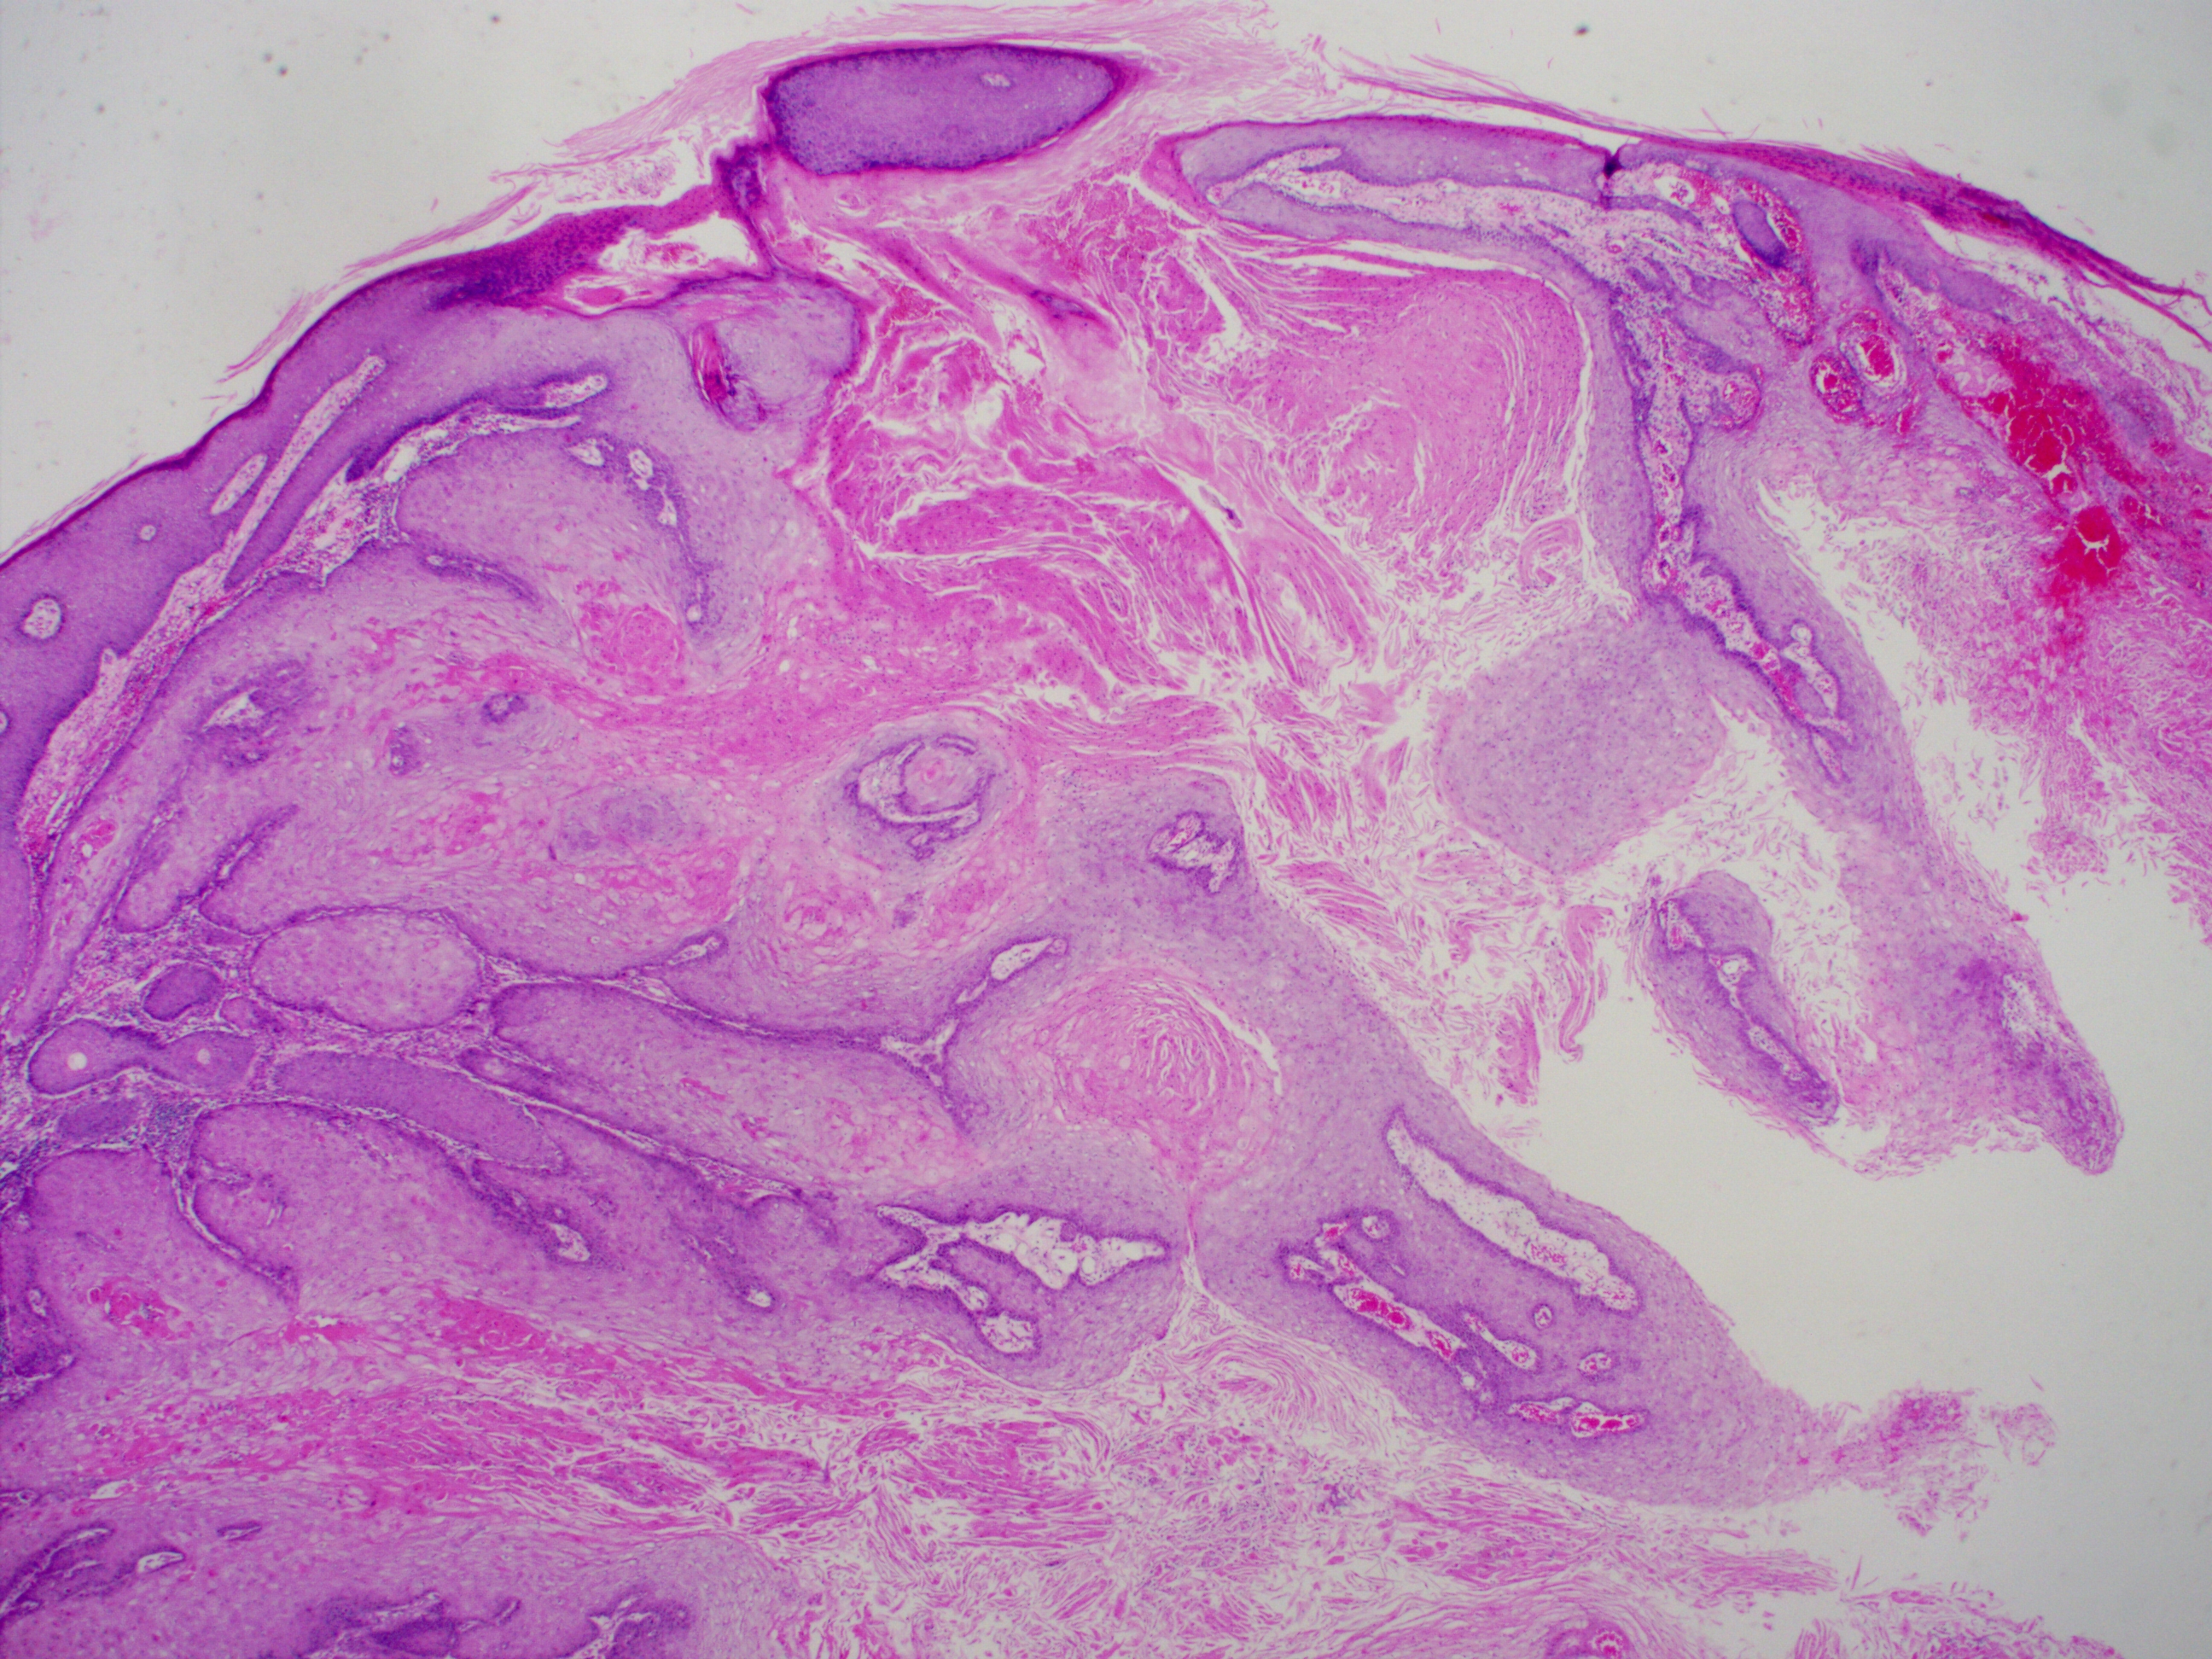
Image 1: H&E stain, original magnification ×20.
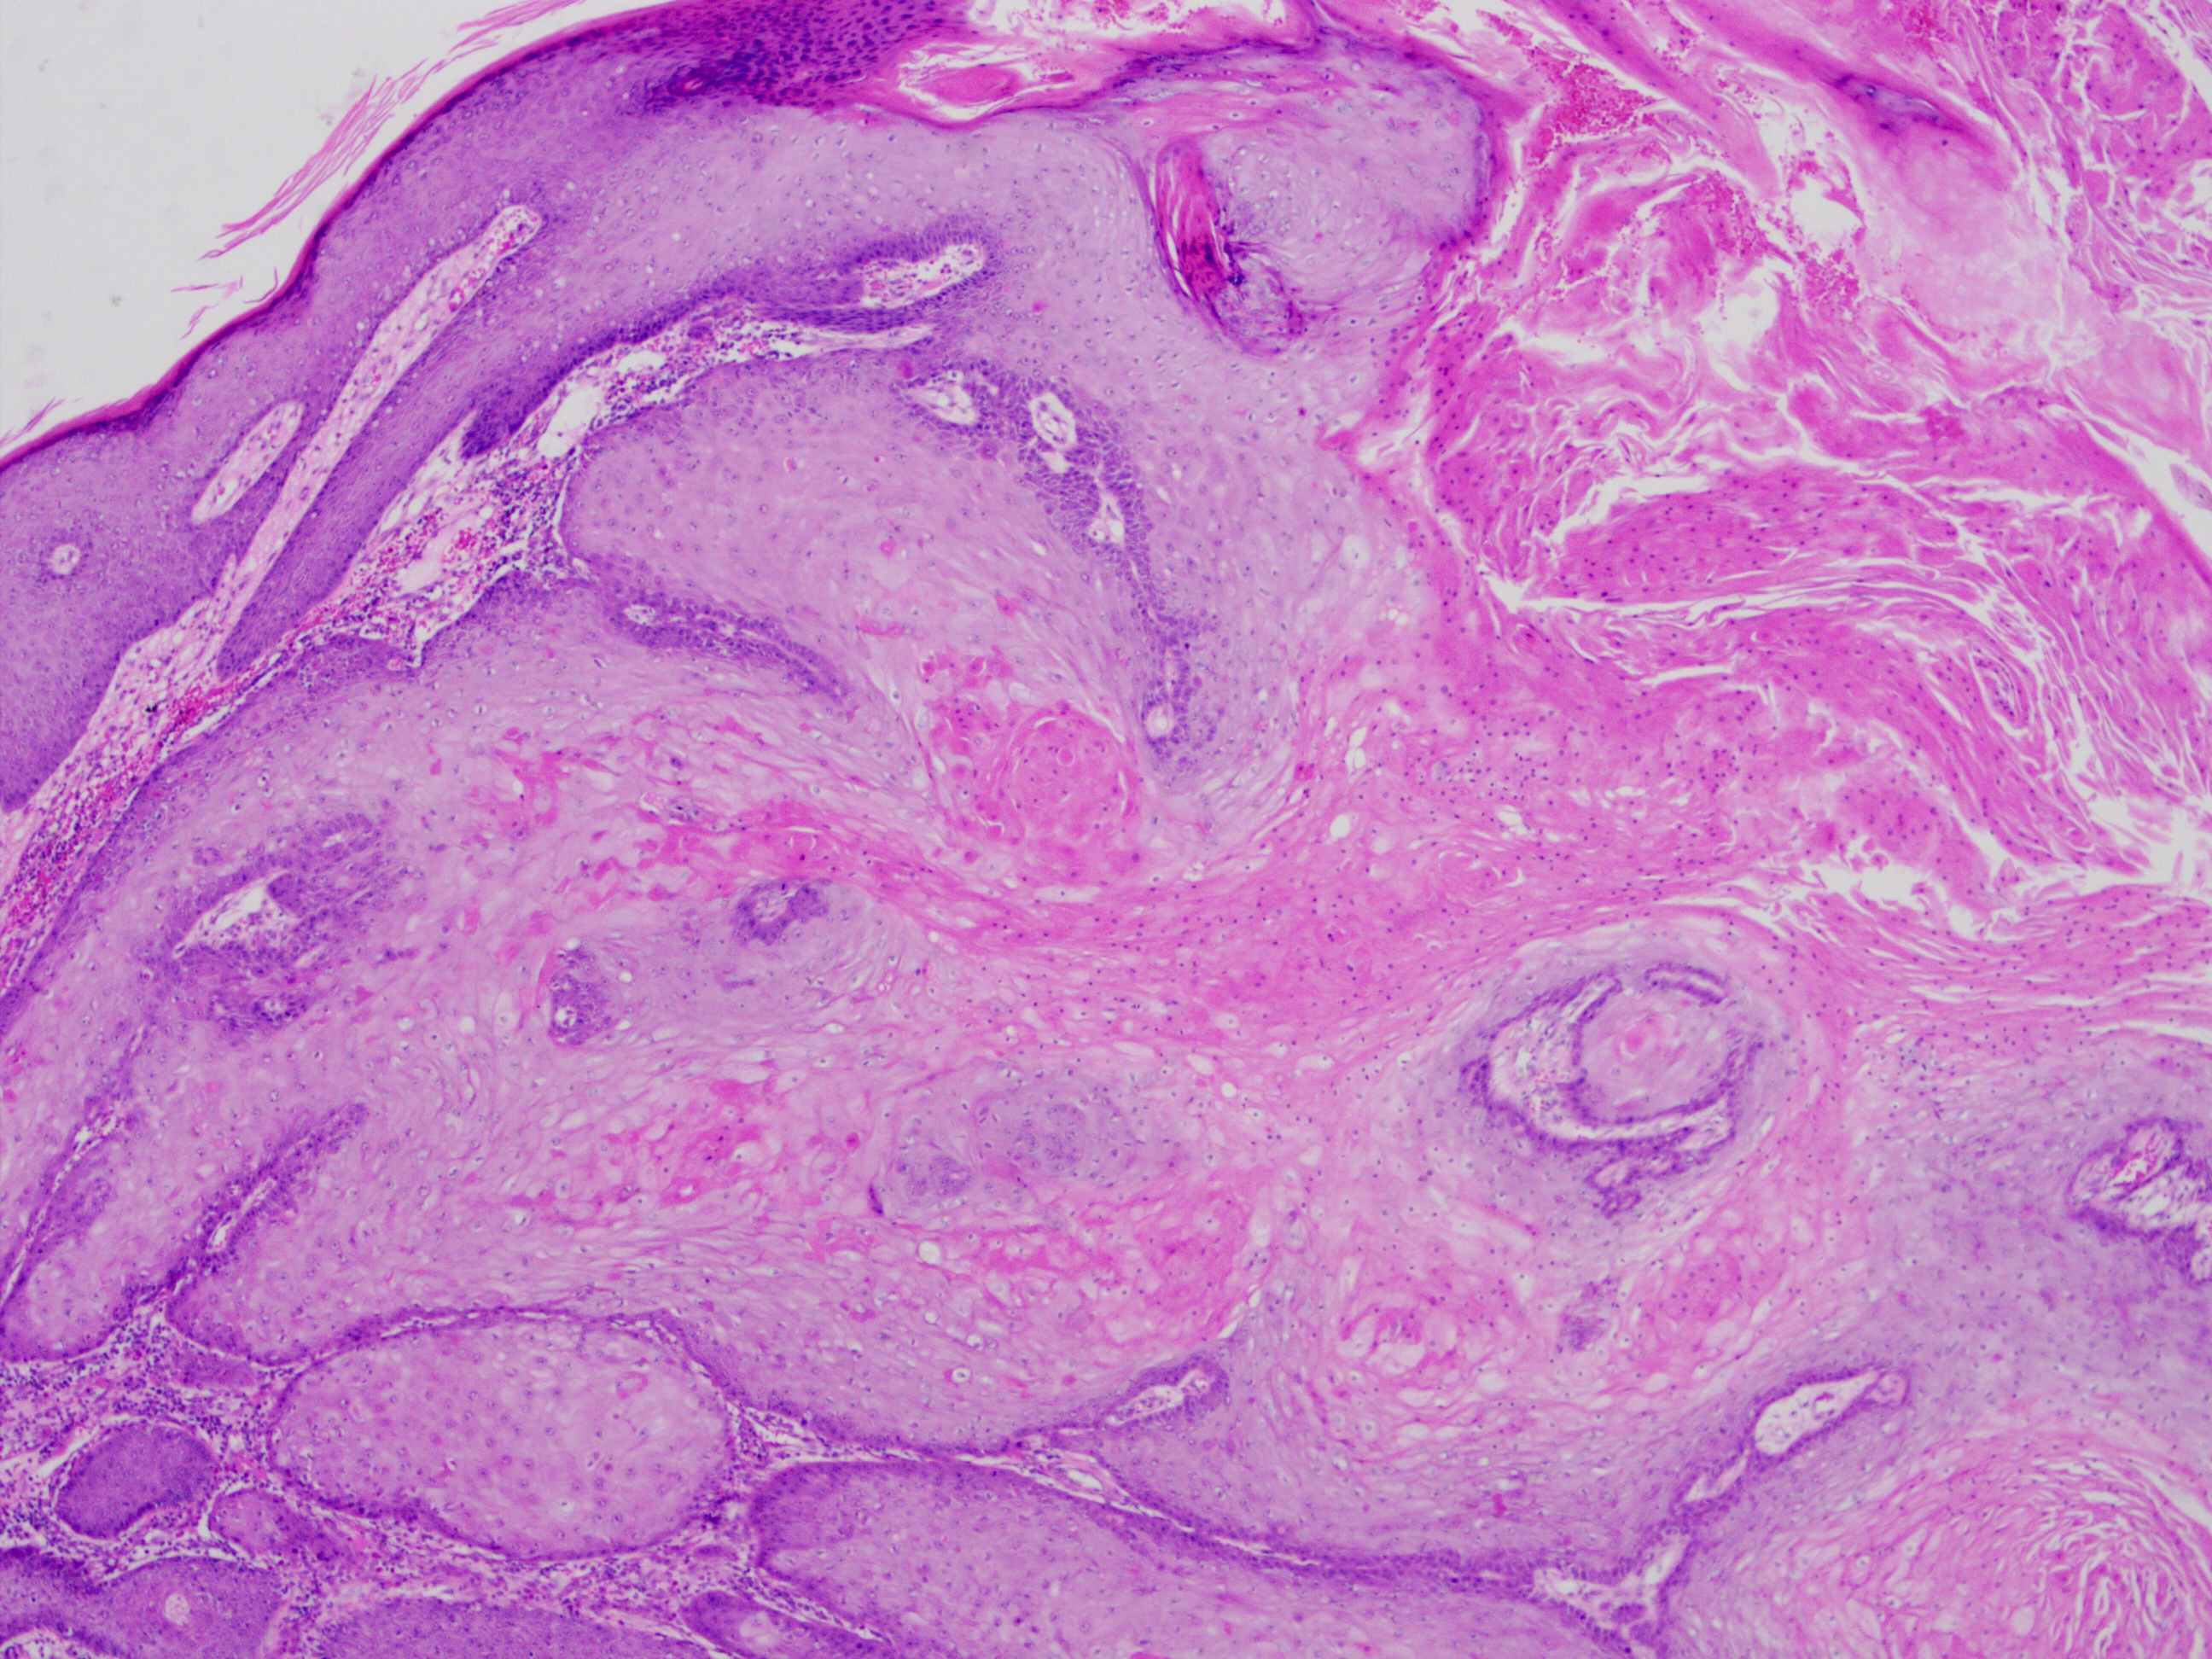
Image 2: H&E stain, original magnification ×40.
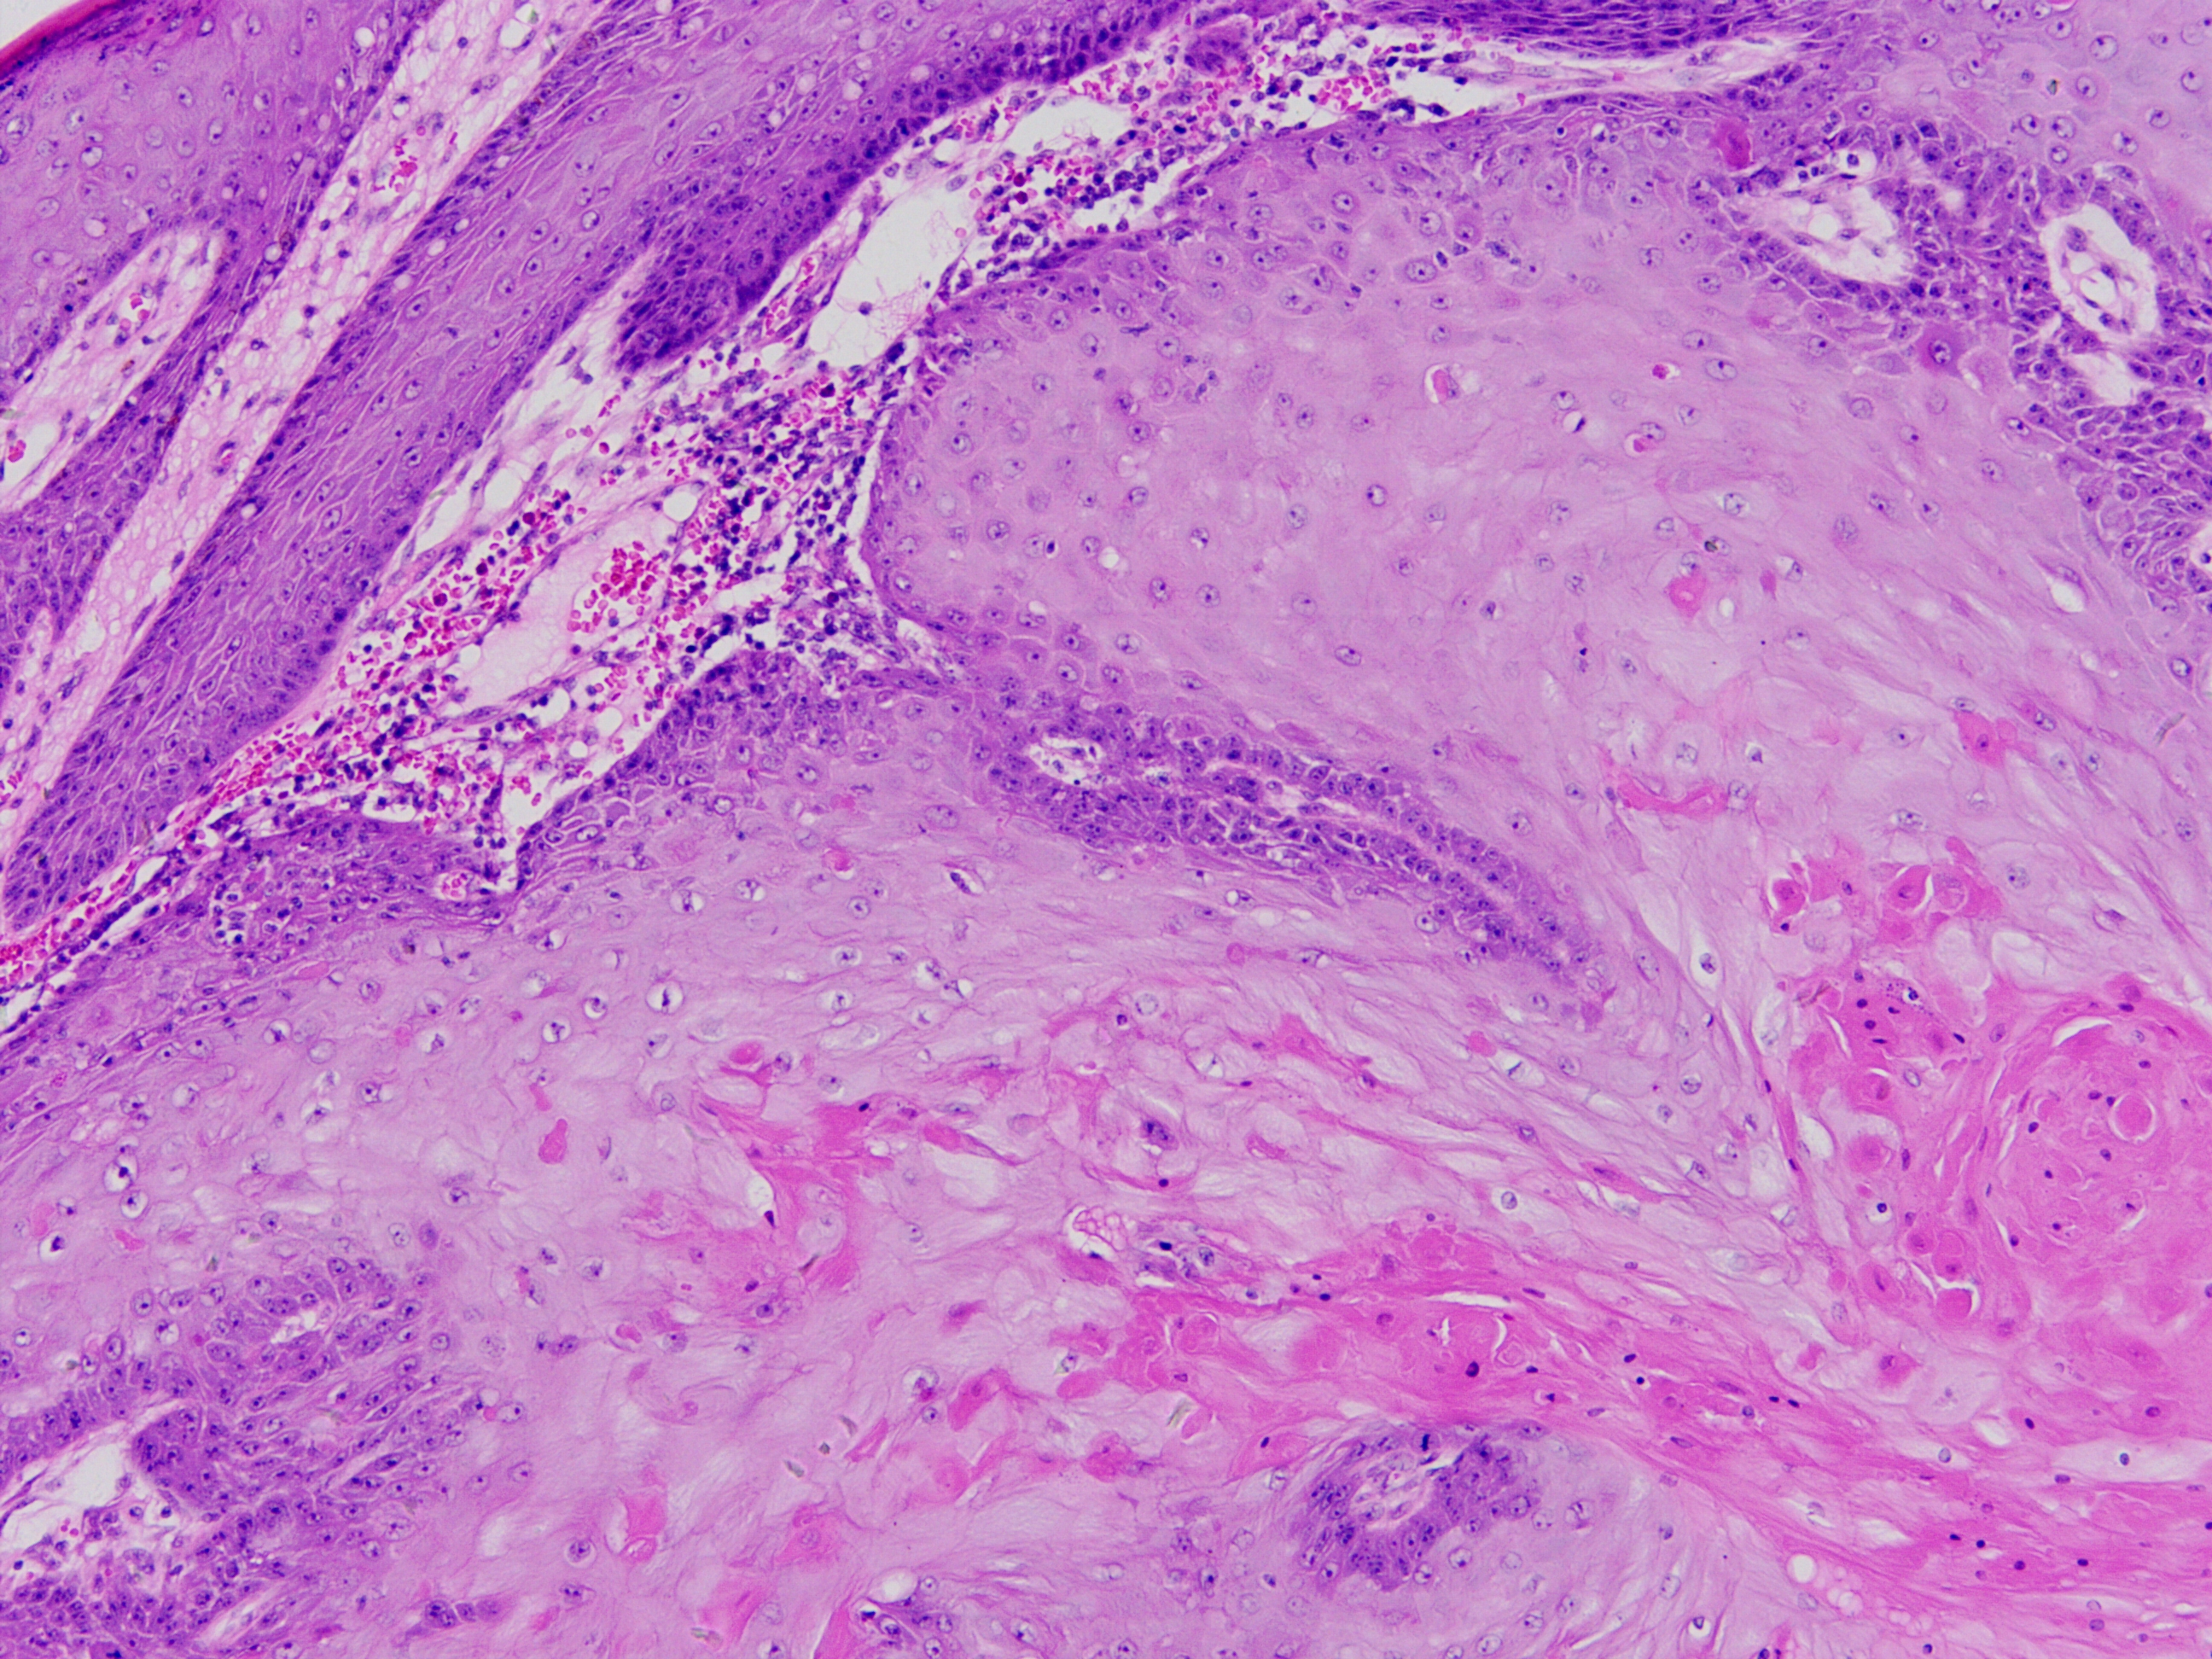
Image 3: H&E stain, original magnification ×100.
Light microscopy, hematoxylin and eosin stain, tissue from the oral cavity or oropharynx. In view is the tumor.
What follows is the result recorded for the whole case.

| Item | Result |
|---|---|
| Diagnosis | squamous cell carcinoma |
| Tumor differentiation | well differentiated |